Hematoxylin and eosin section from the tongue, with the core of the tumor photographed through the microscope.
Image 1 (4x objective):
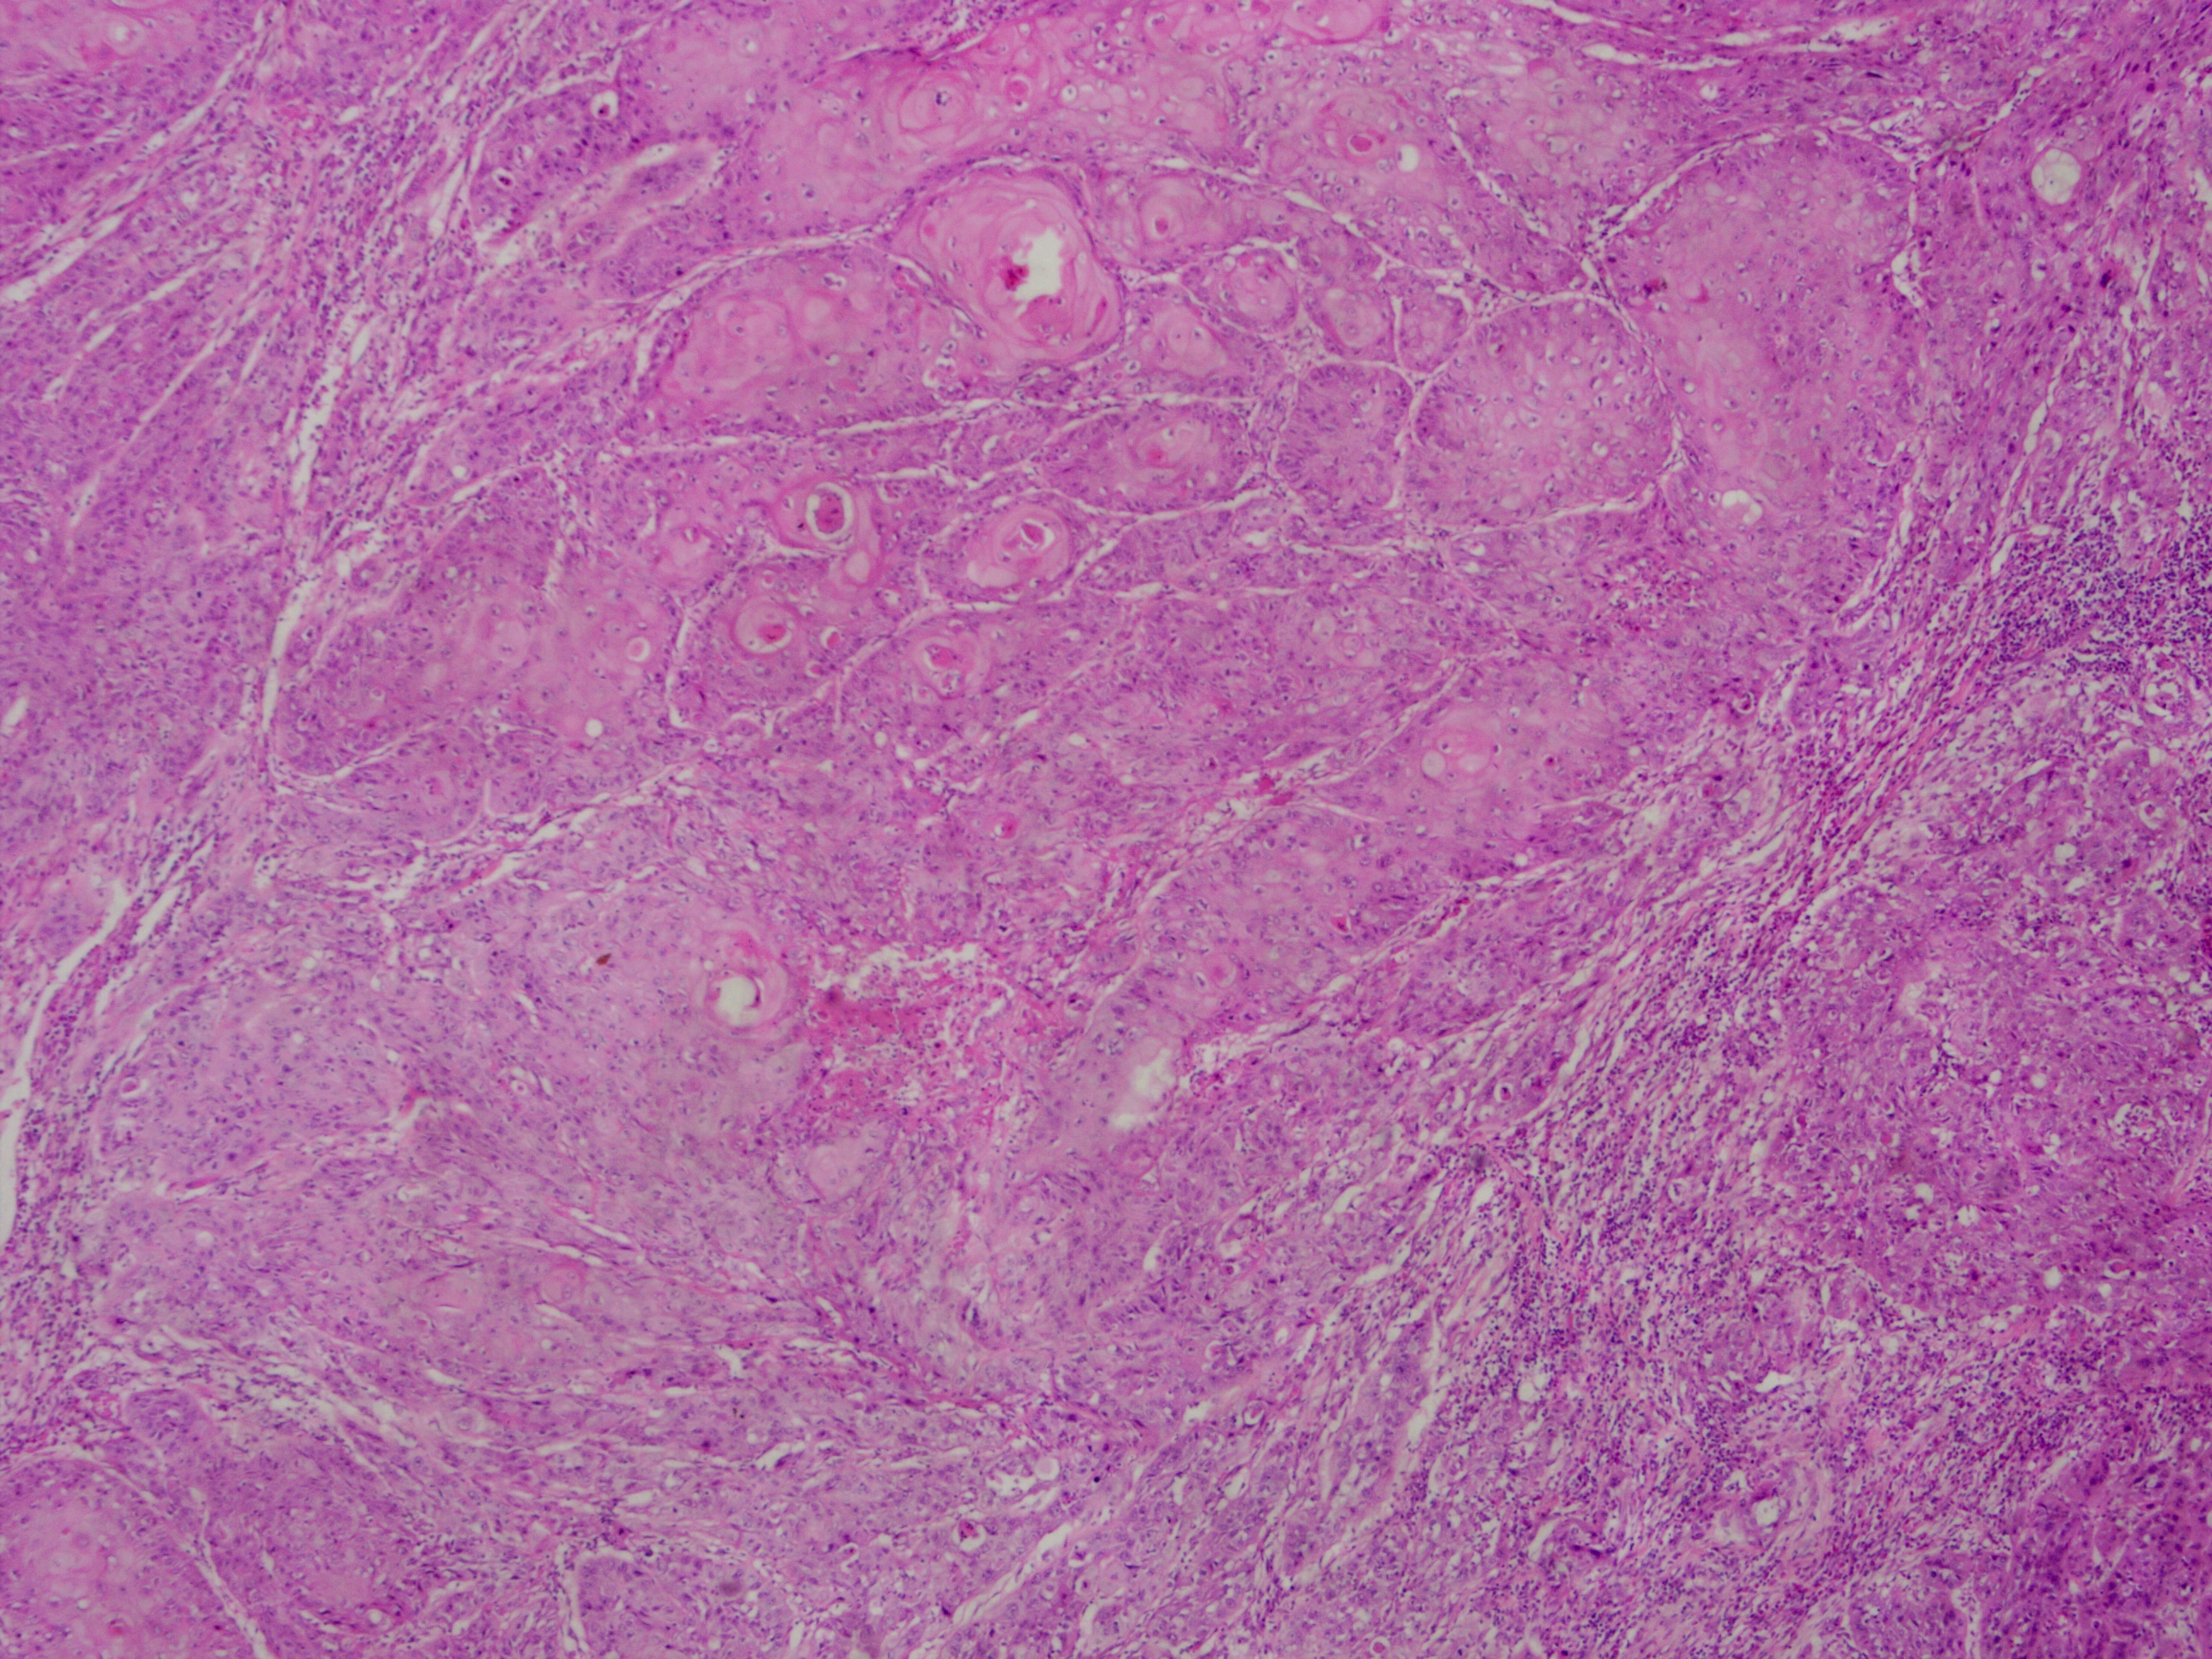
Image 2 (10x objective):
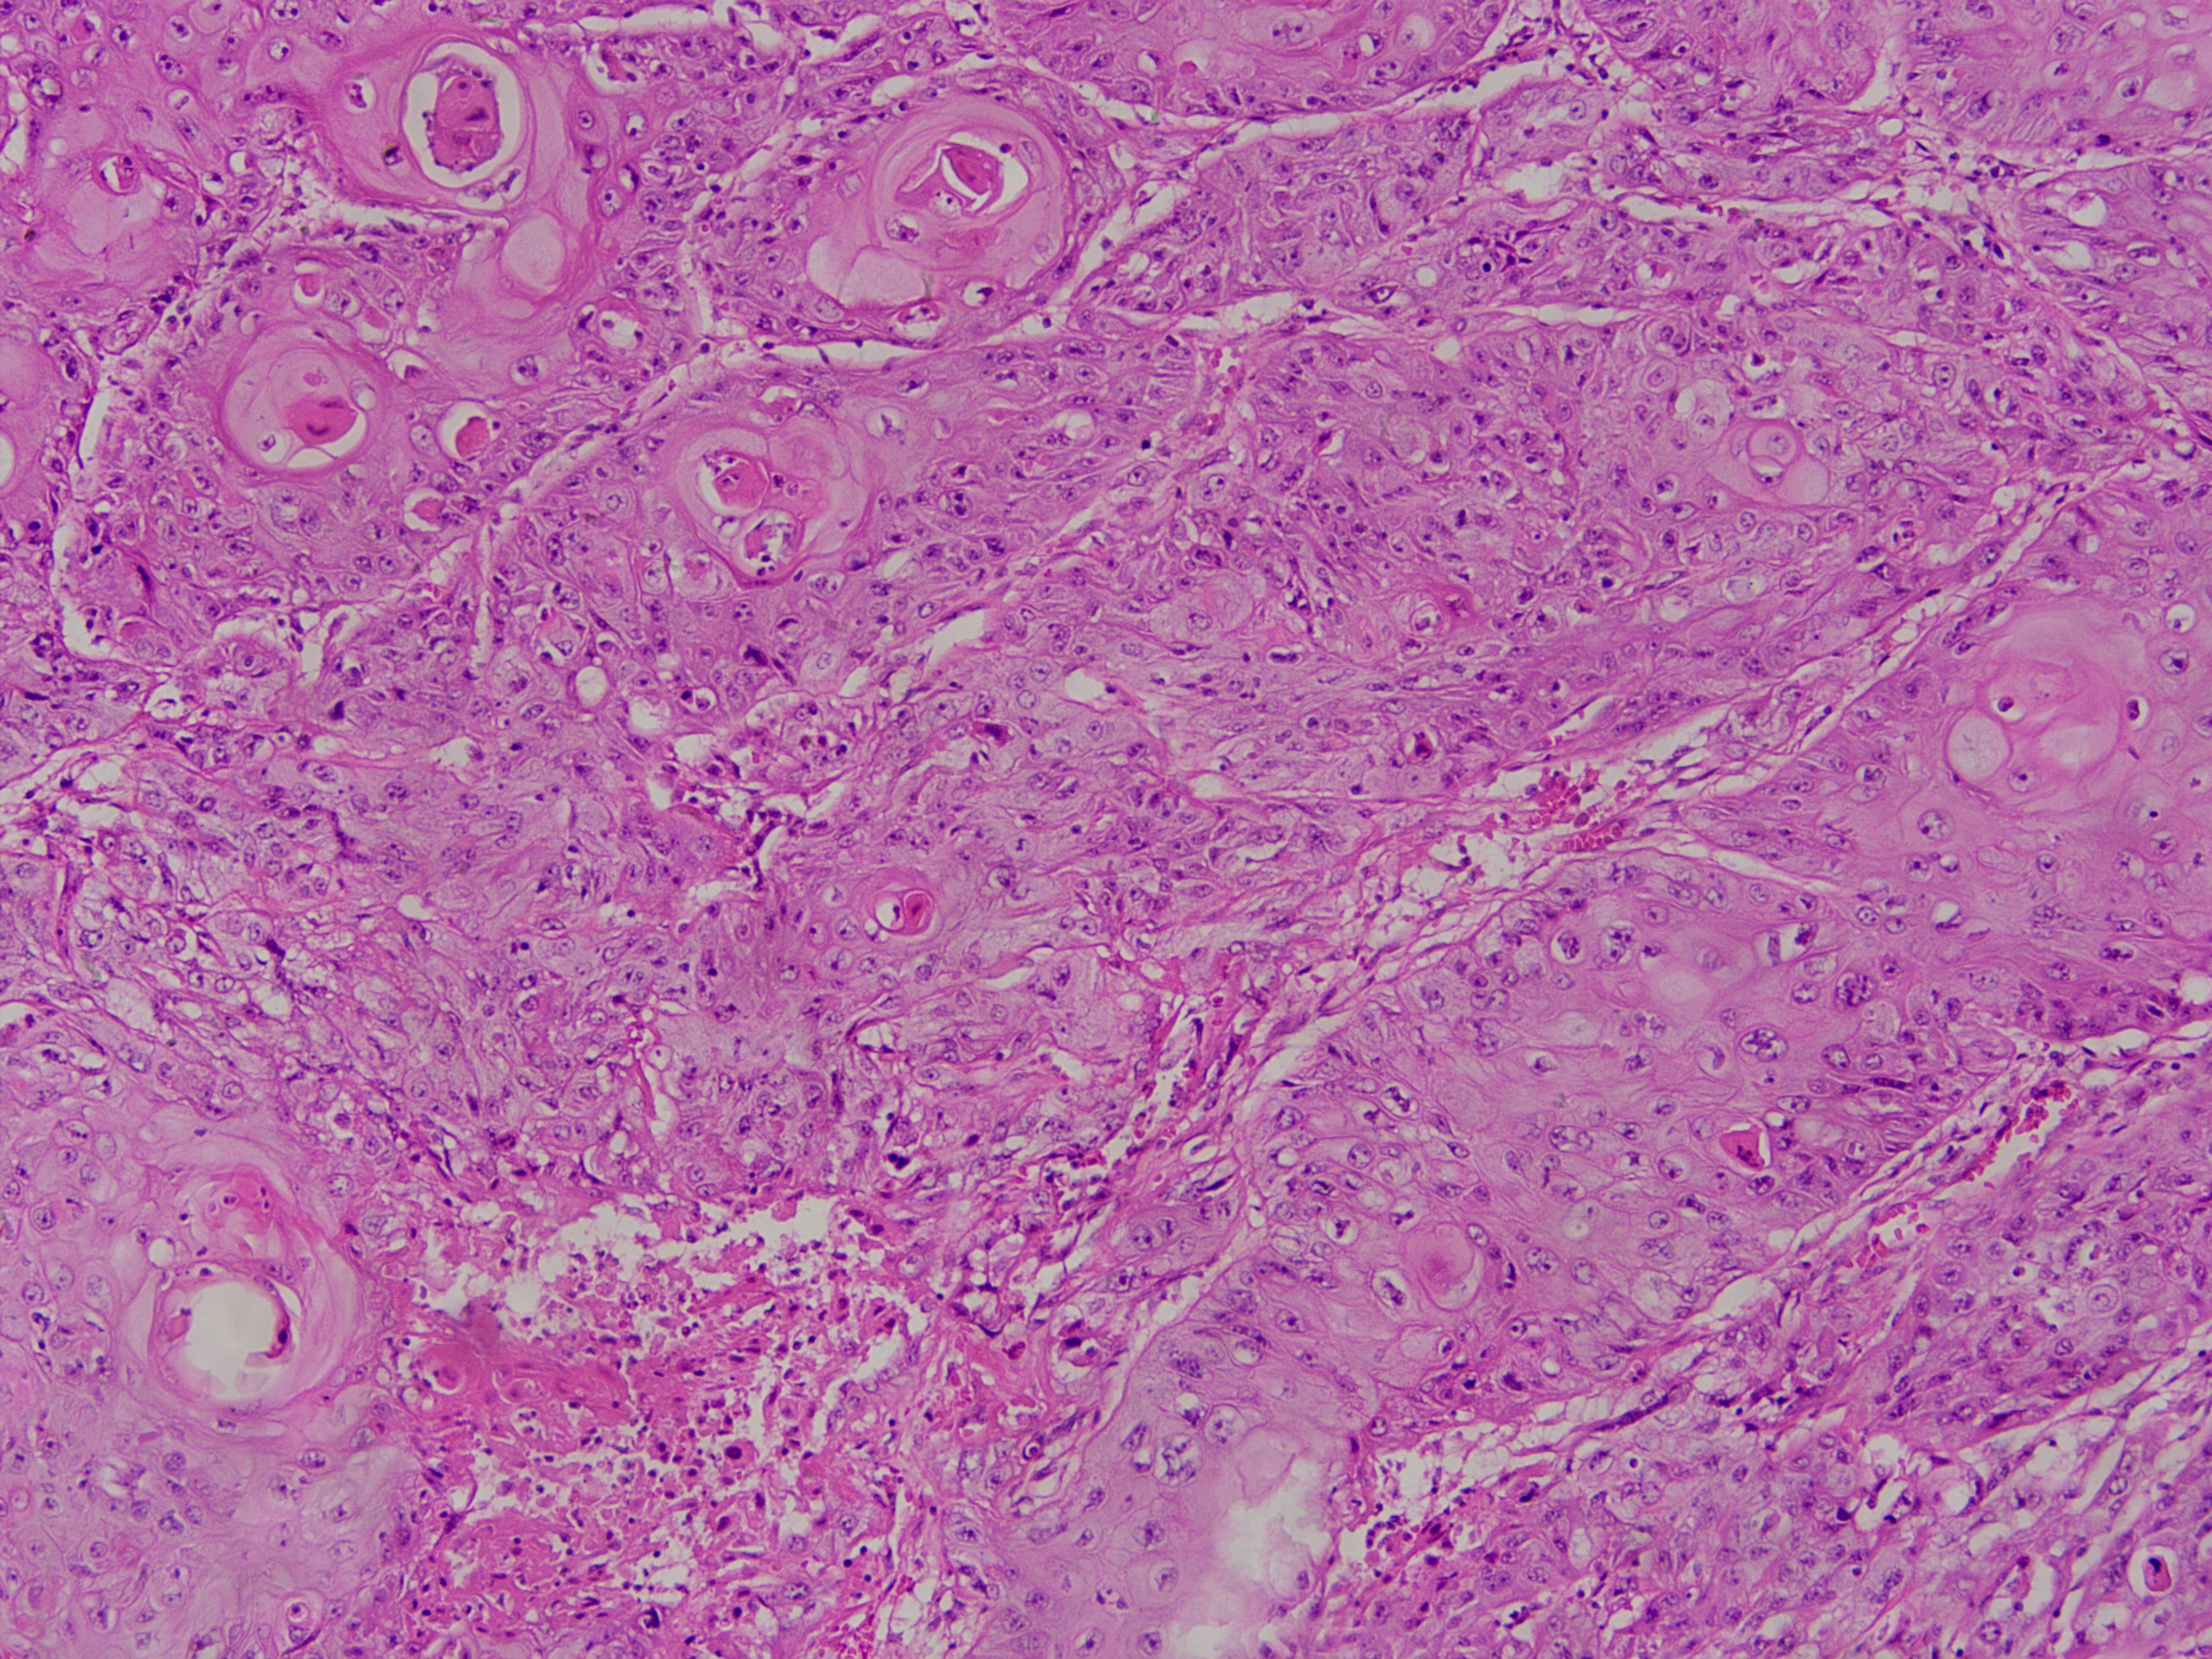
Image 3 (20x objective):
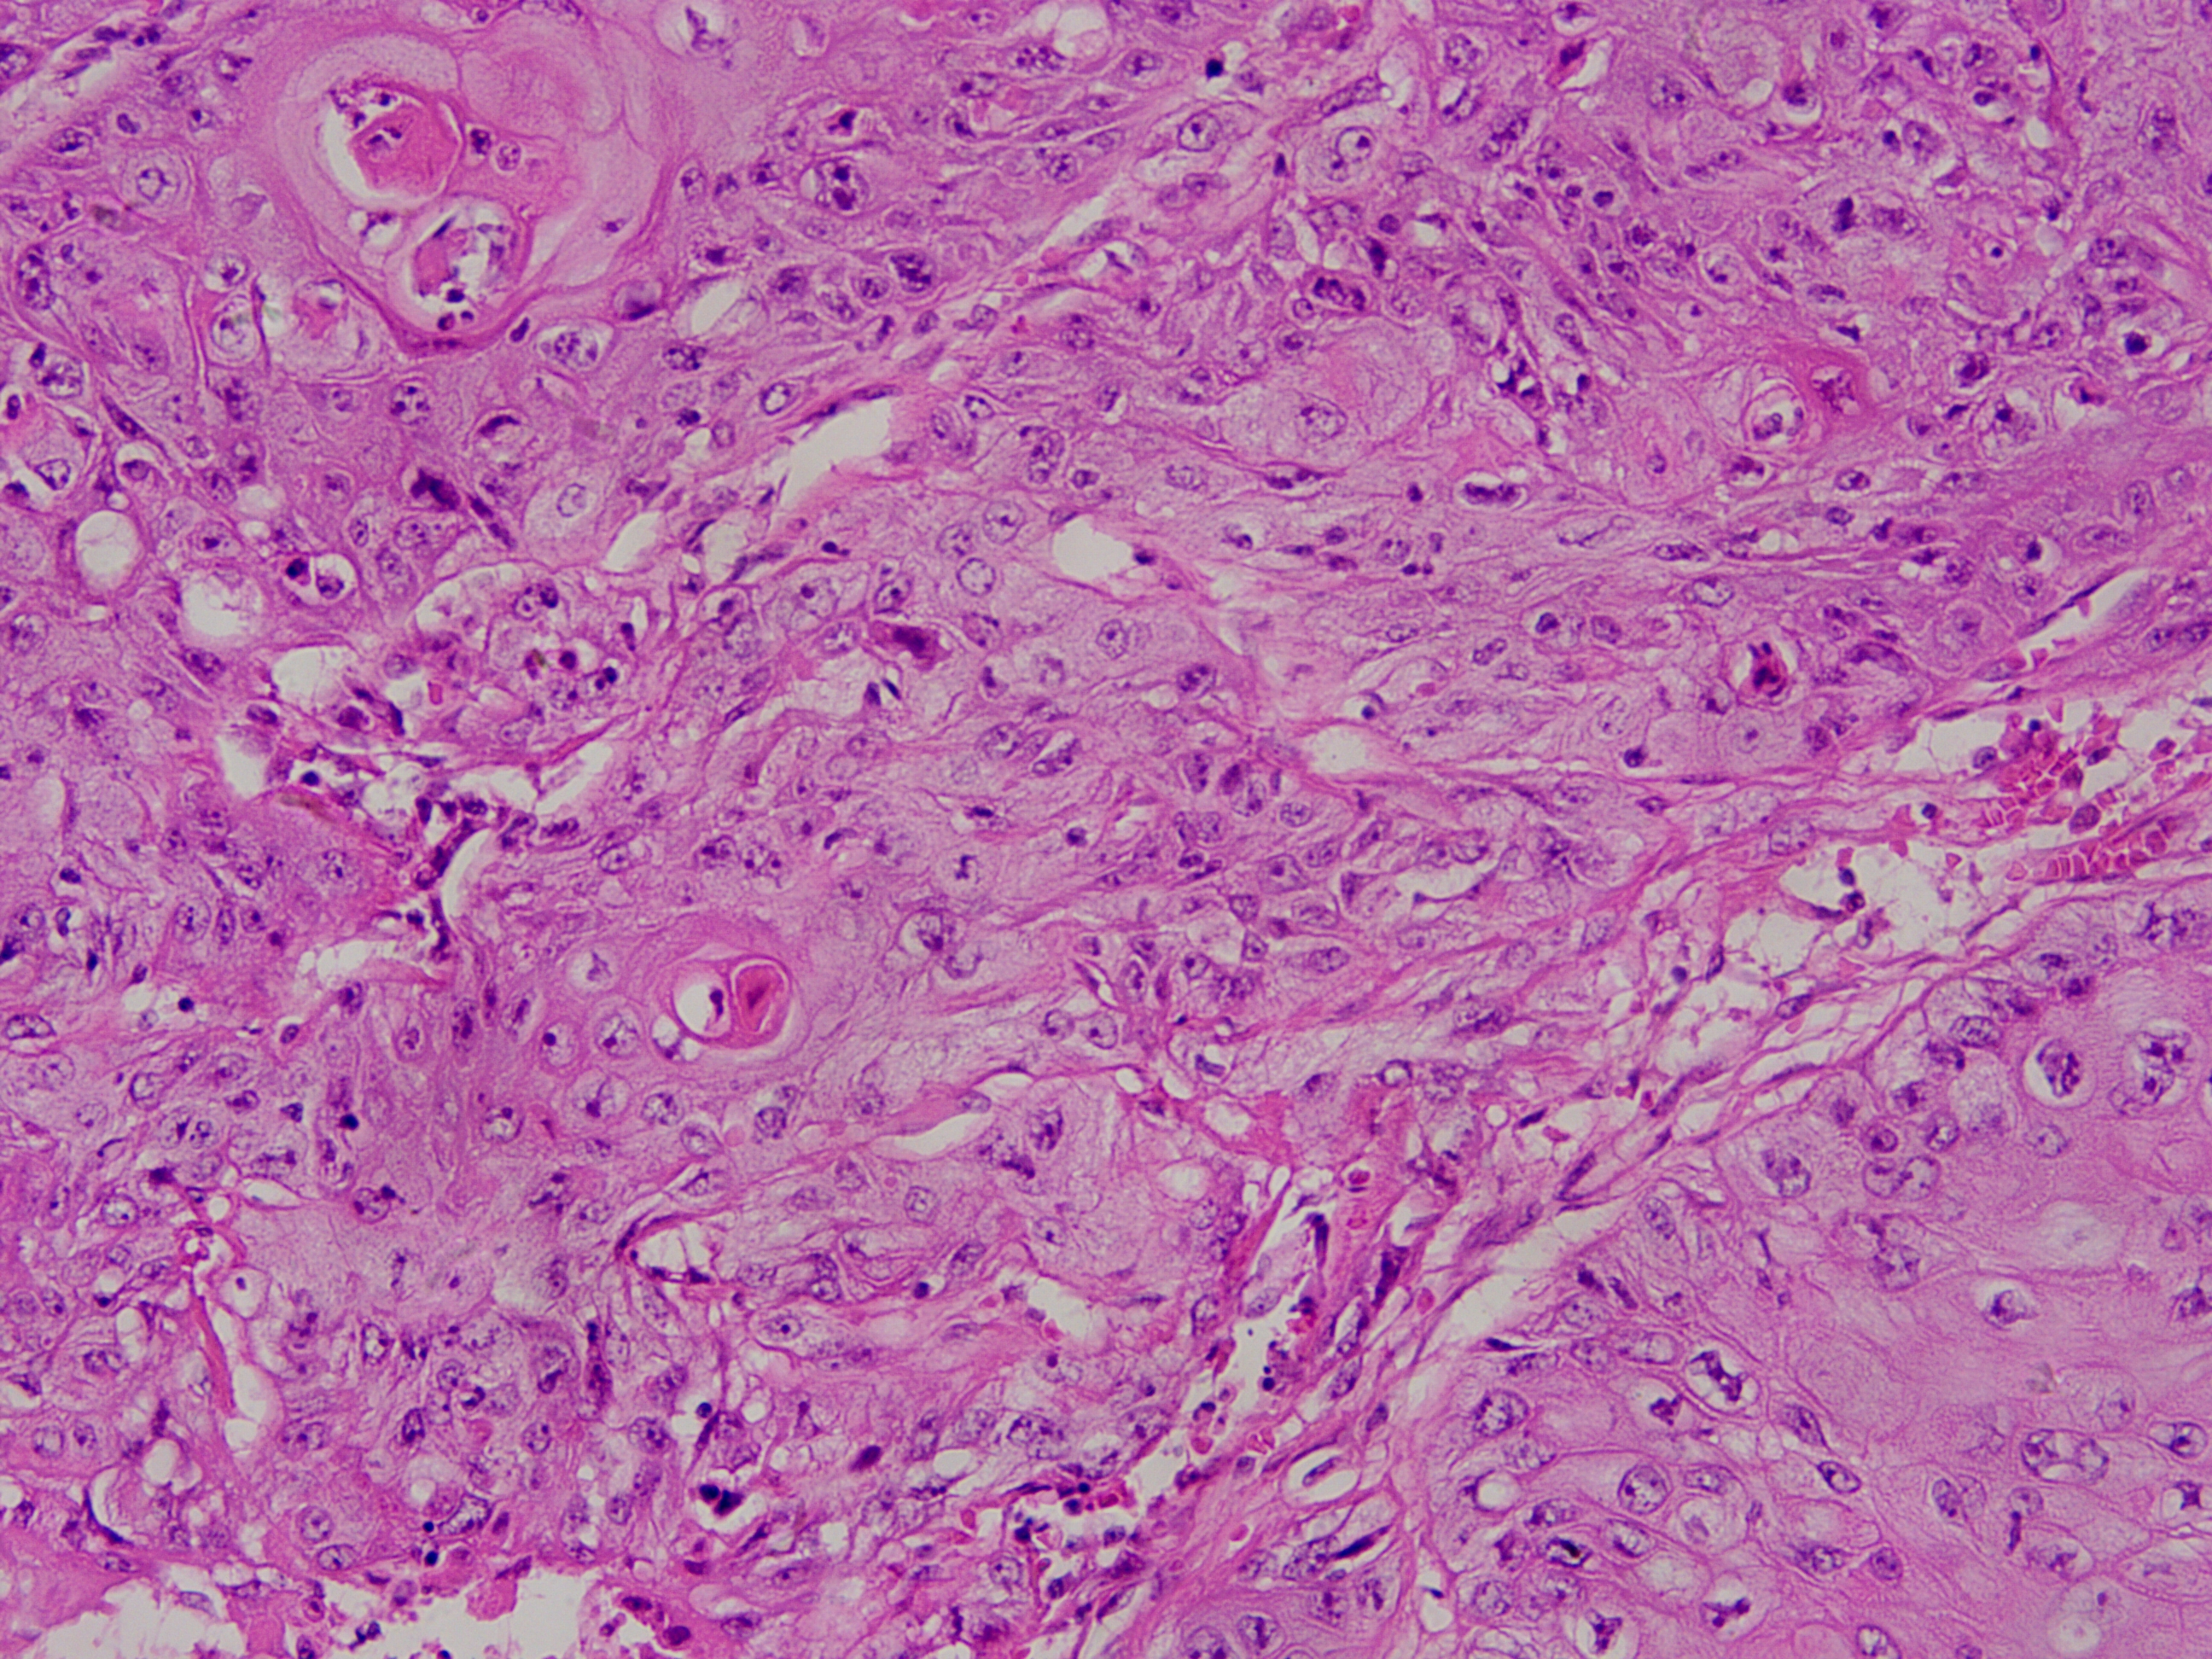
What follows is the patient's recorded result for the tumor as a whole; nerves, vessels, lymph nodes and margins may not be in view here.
The patient's tumor was reported as moderately differentiated squamous cell carcinoma of the tongue. There is no record of perineural invasion, vascular invasion or regional lymph node metastasis. The surgical margin was recorded as clear of tumor.